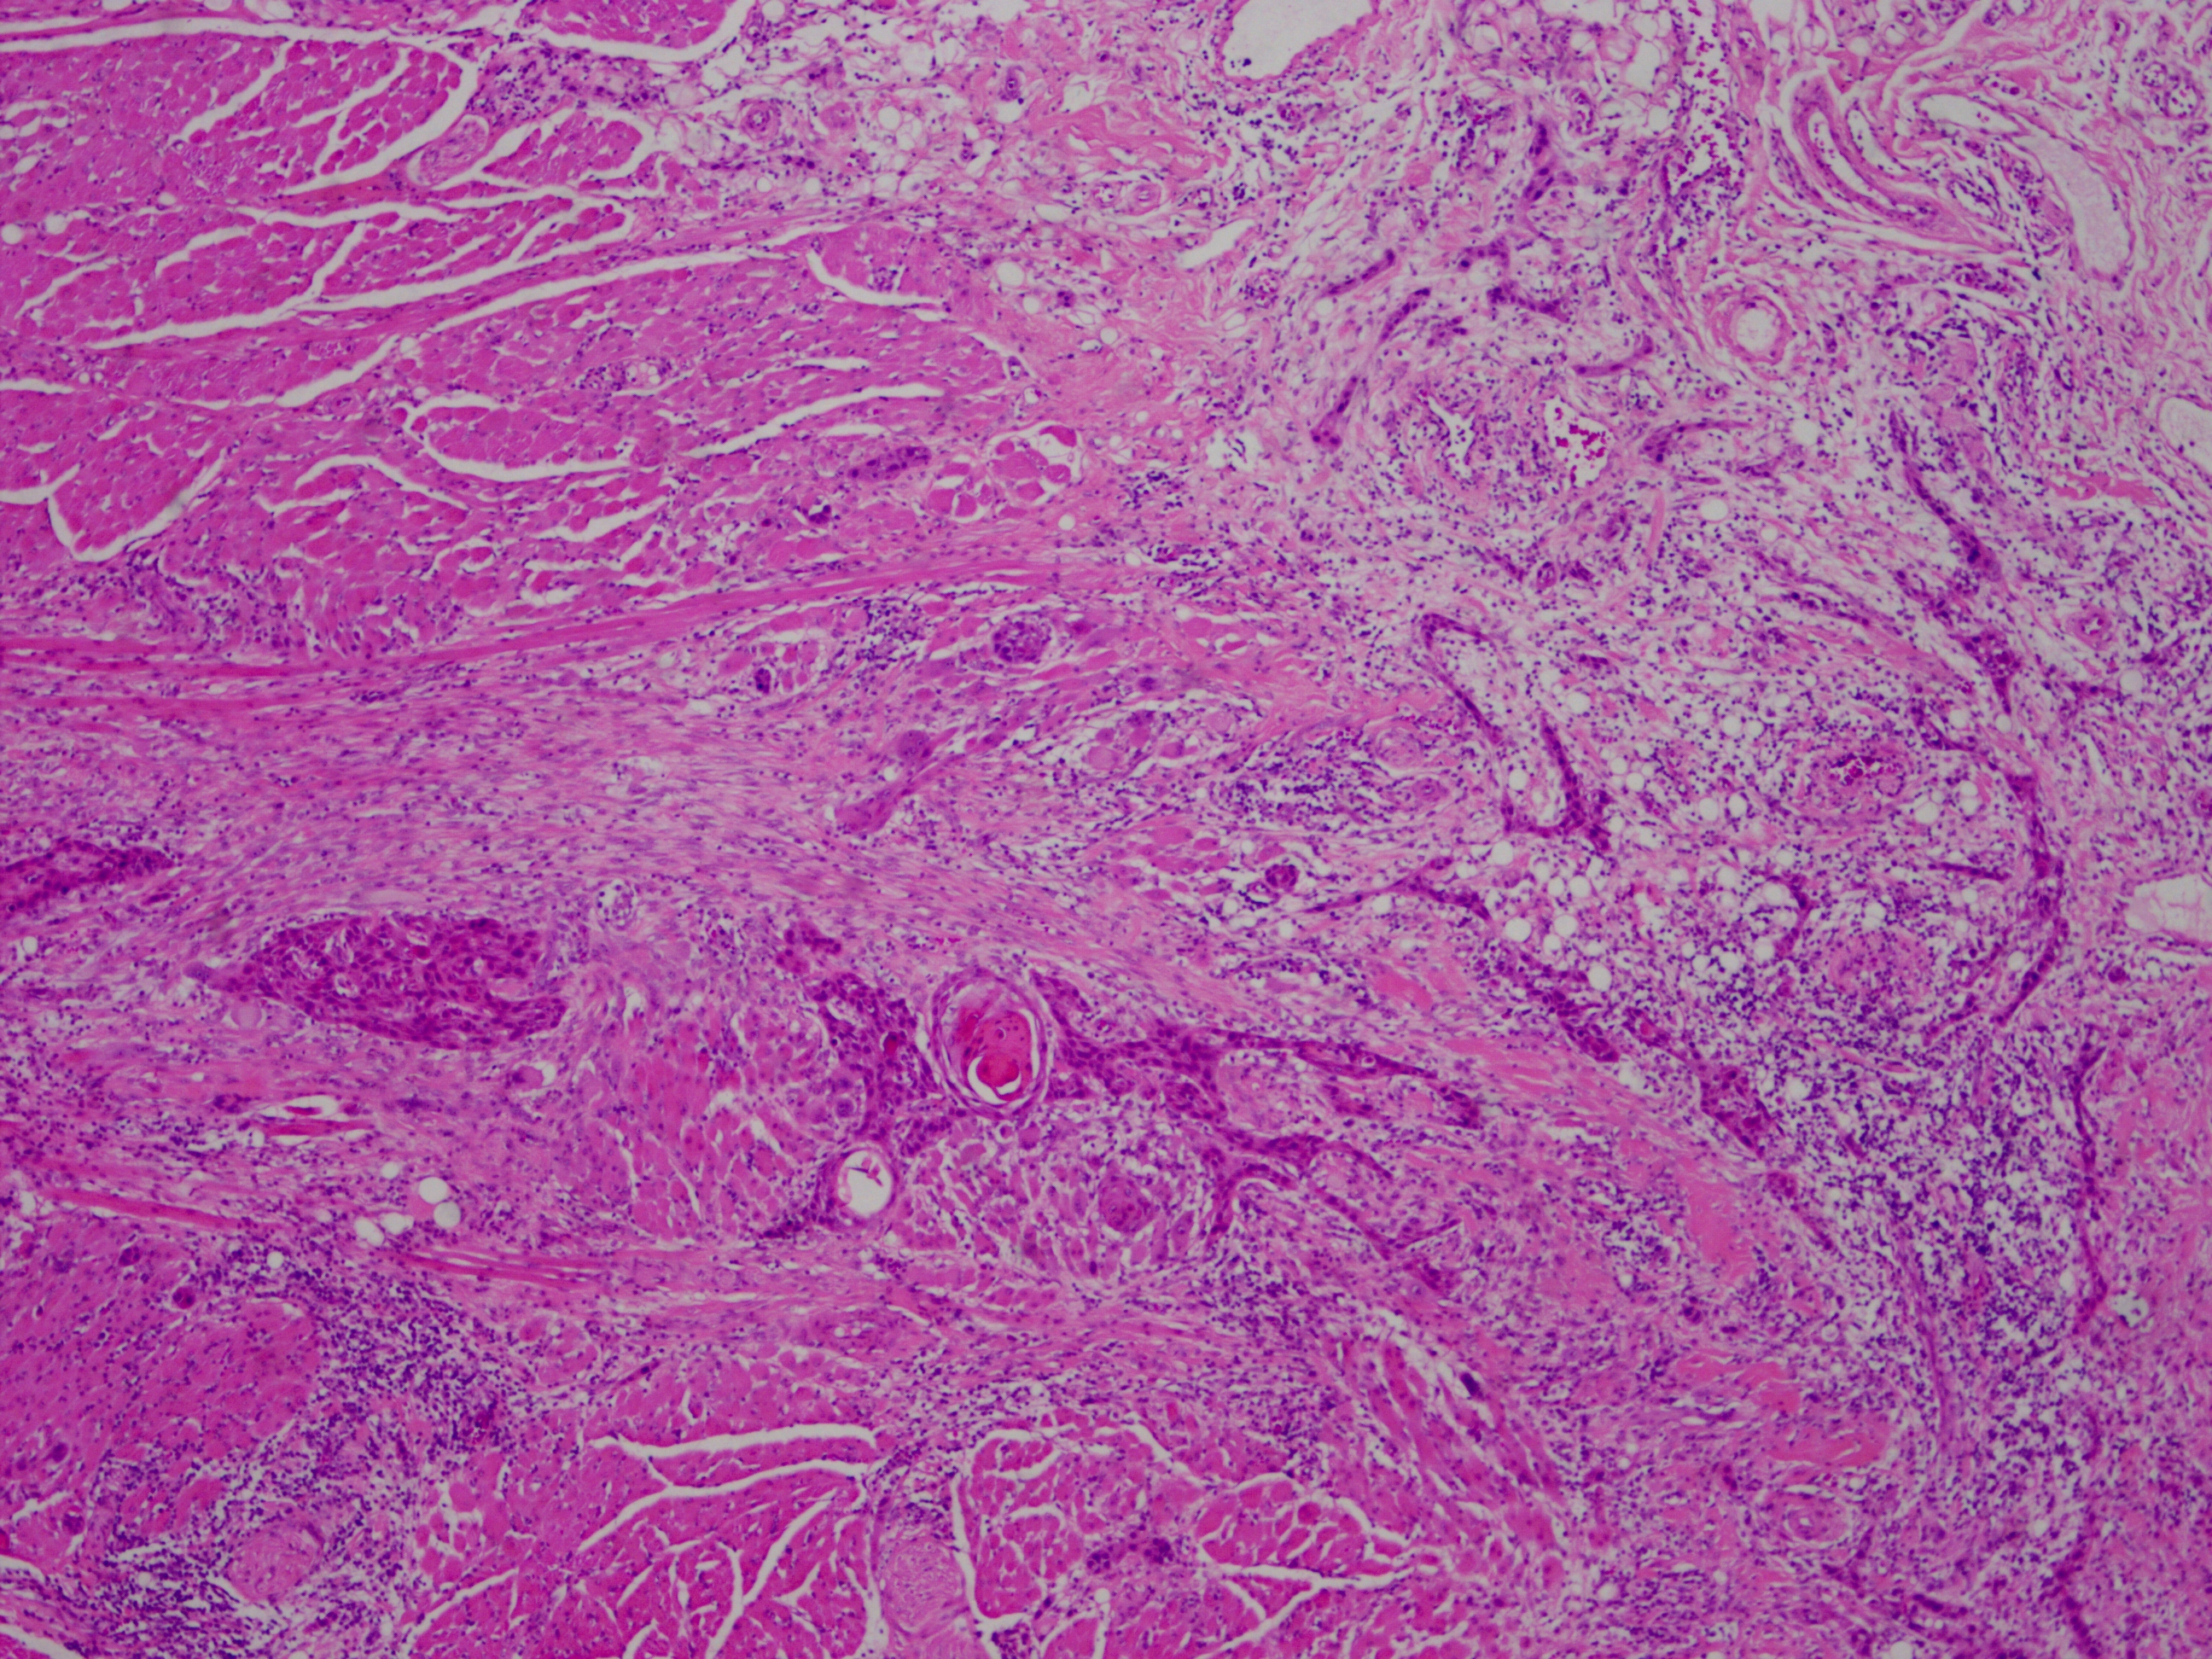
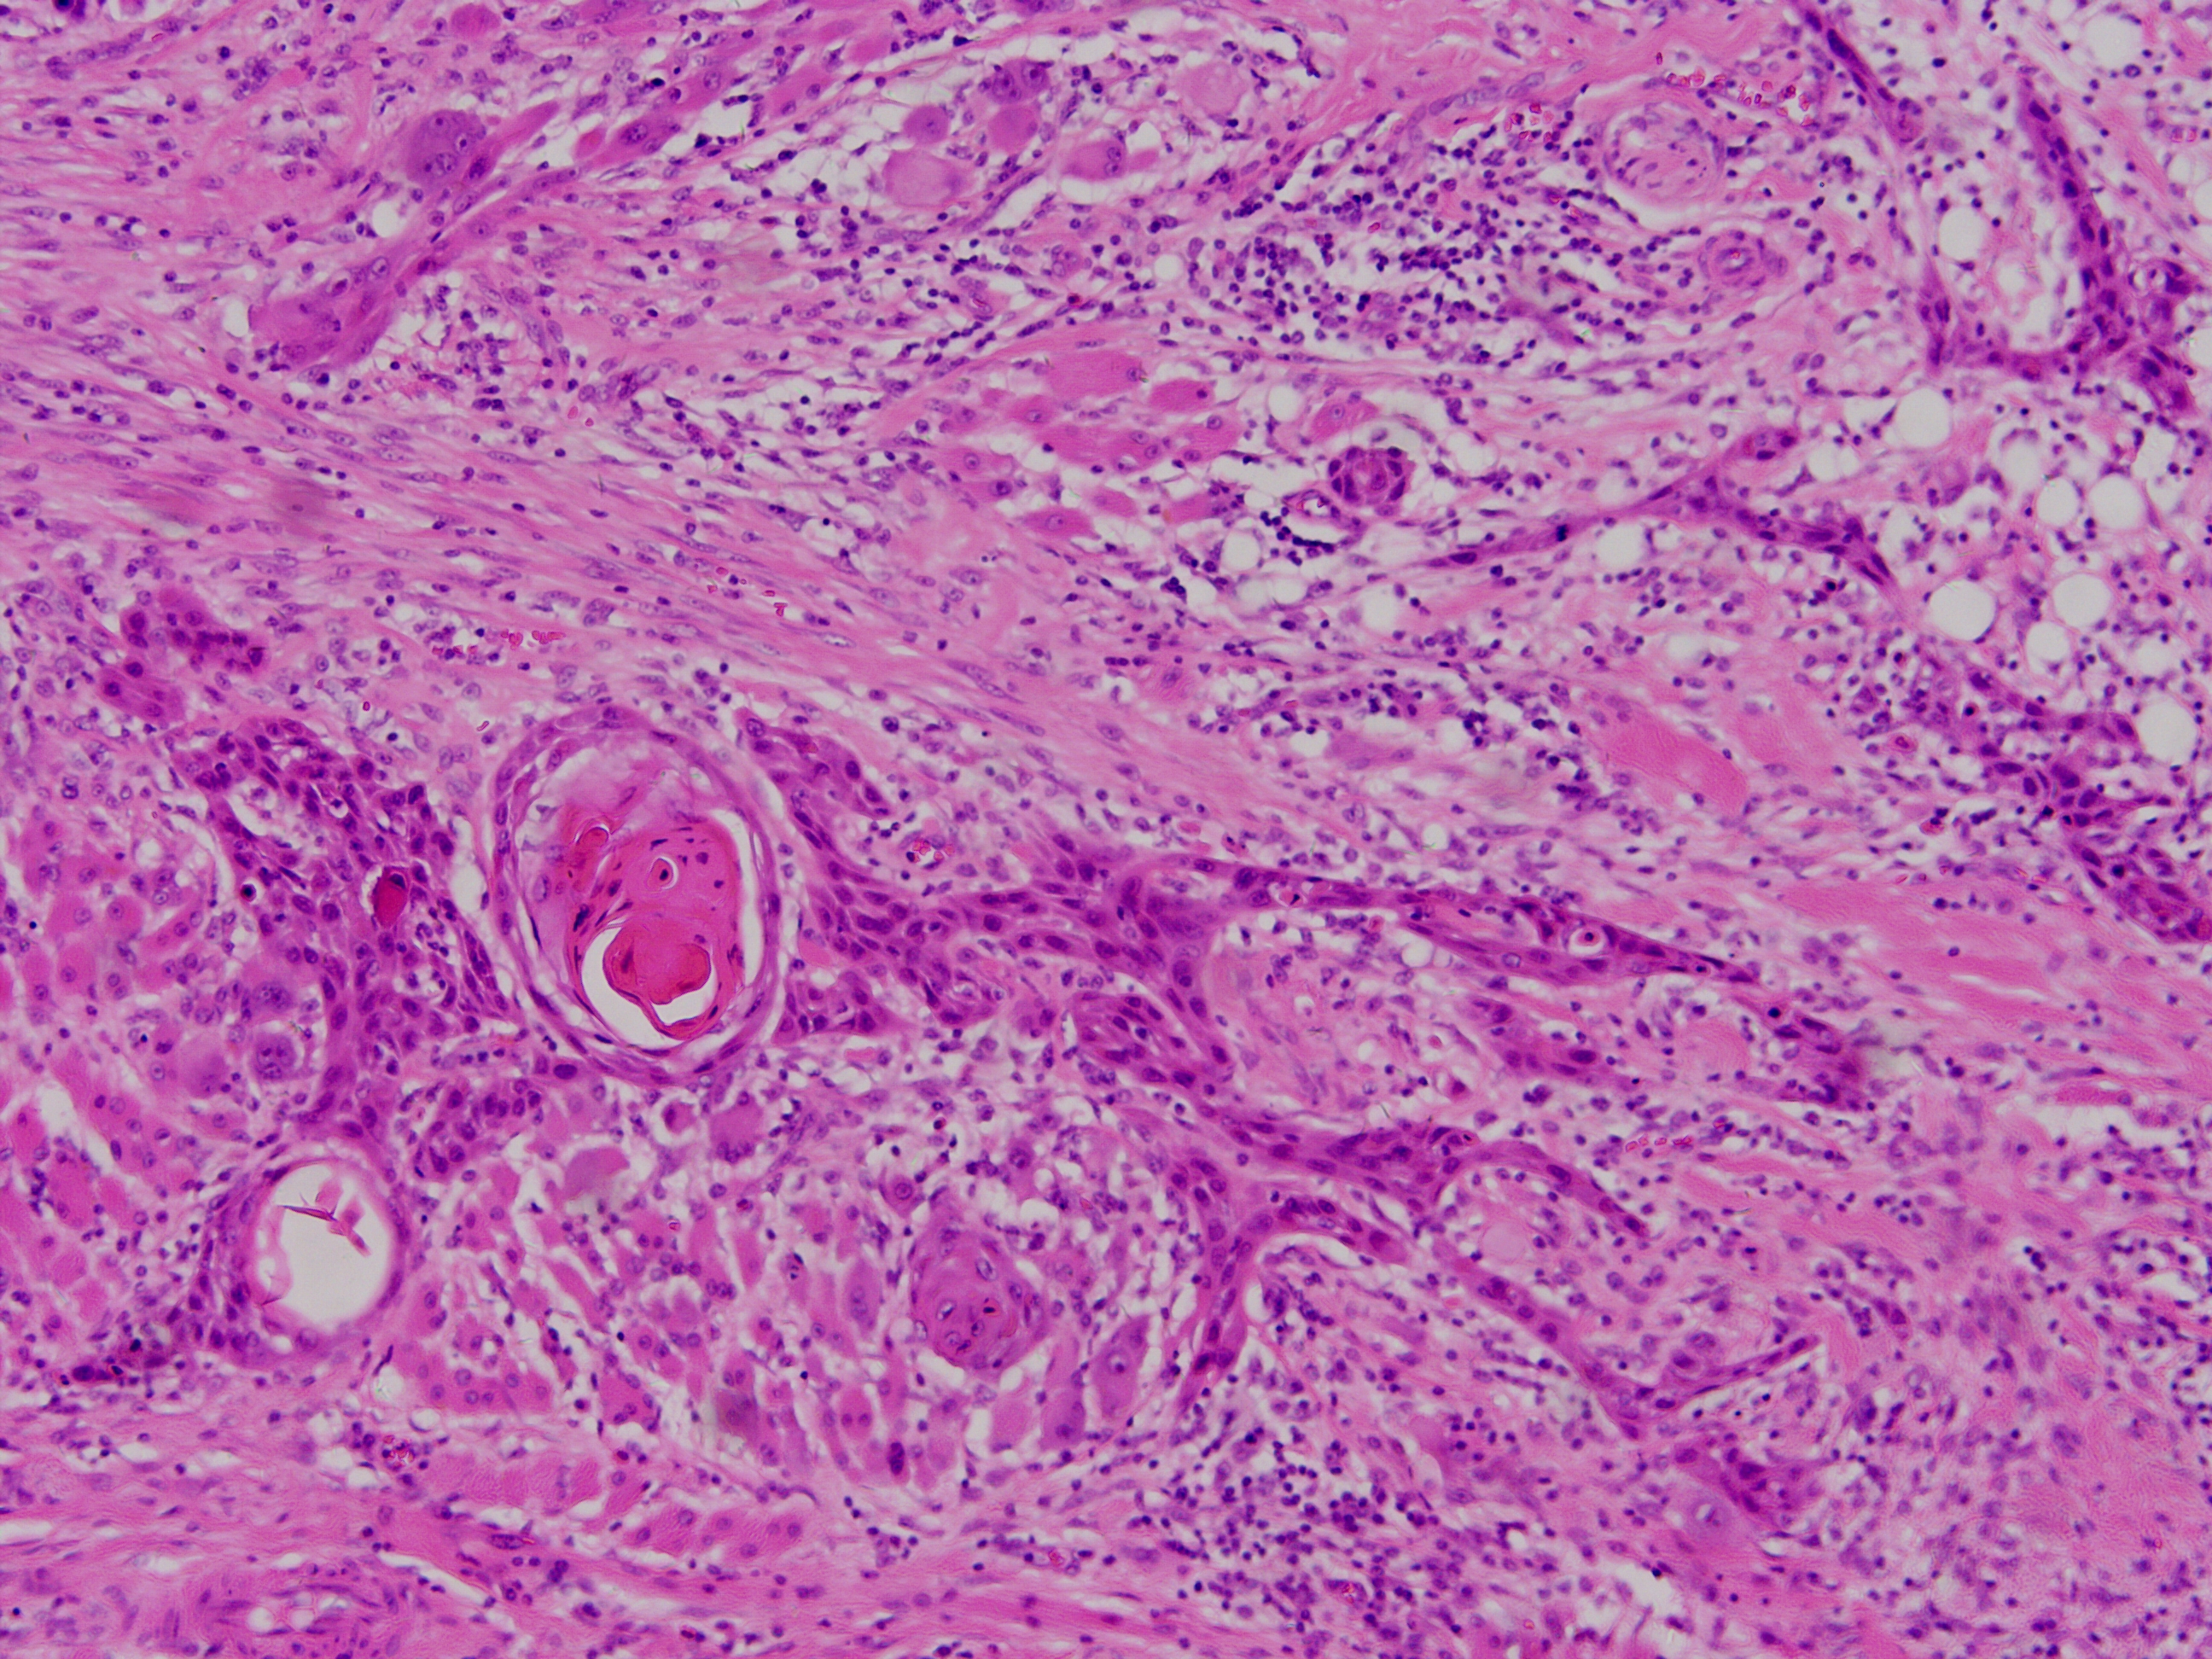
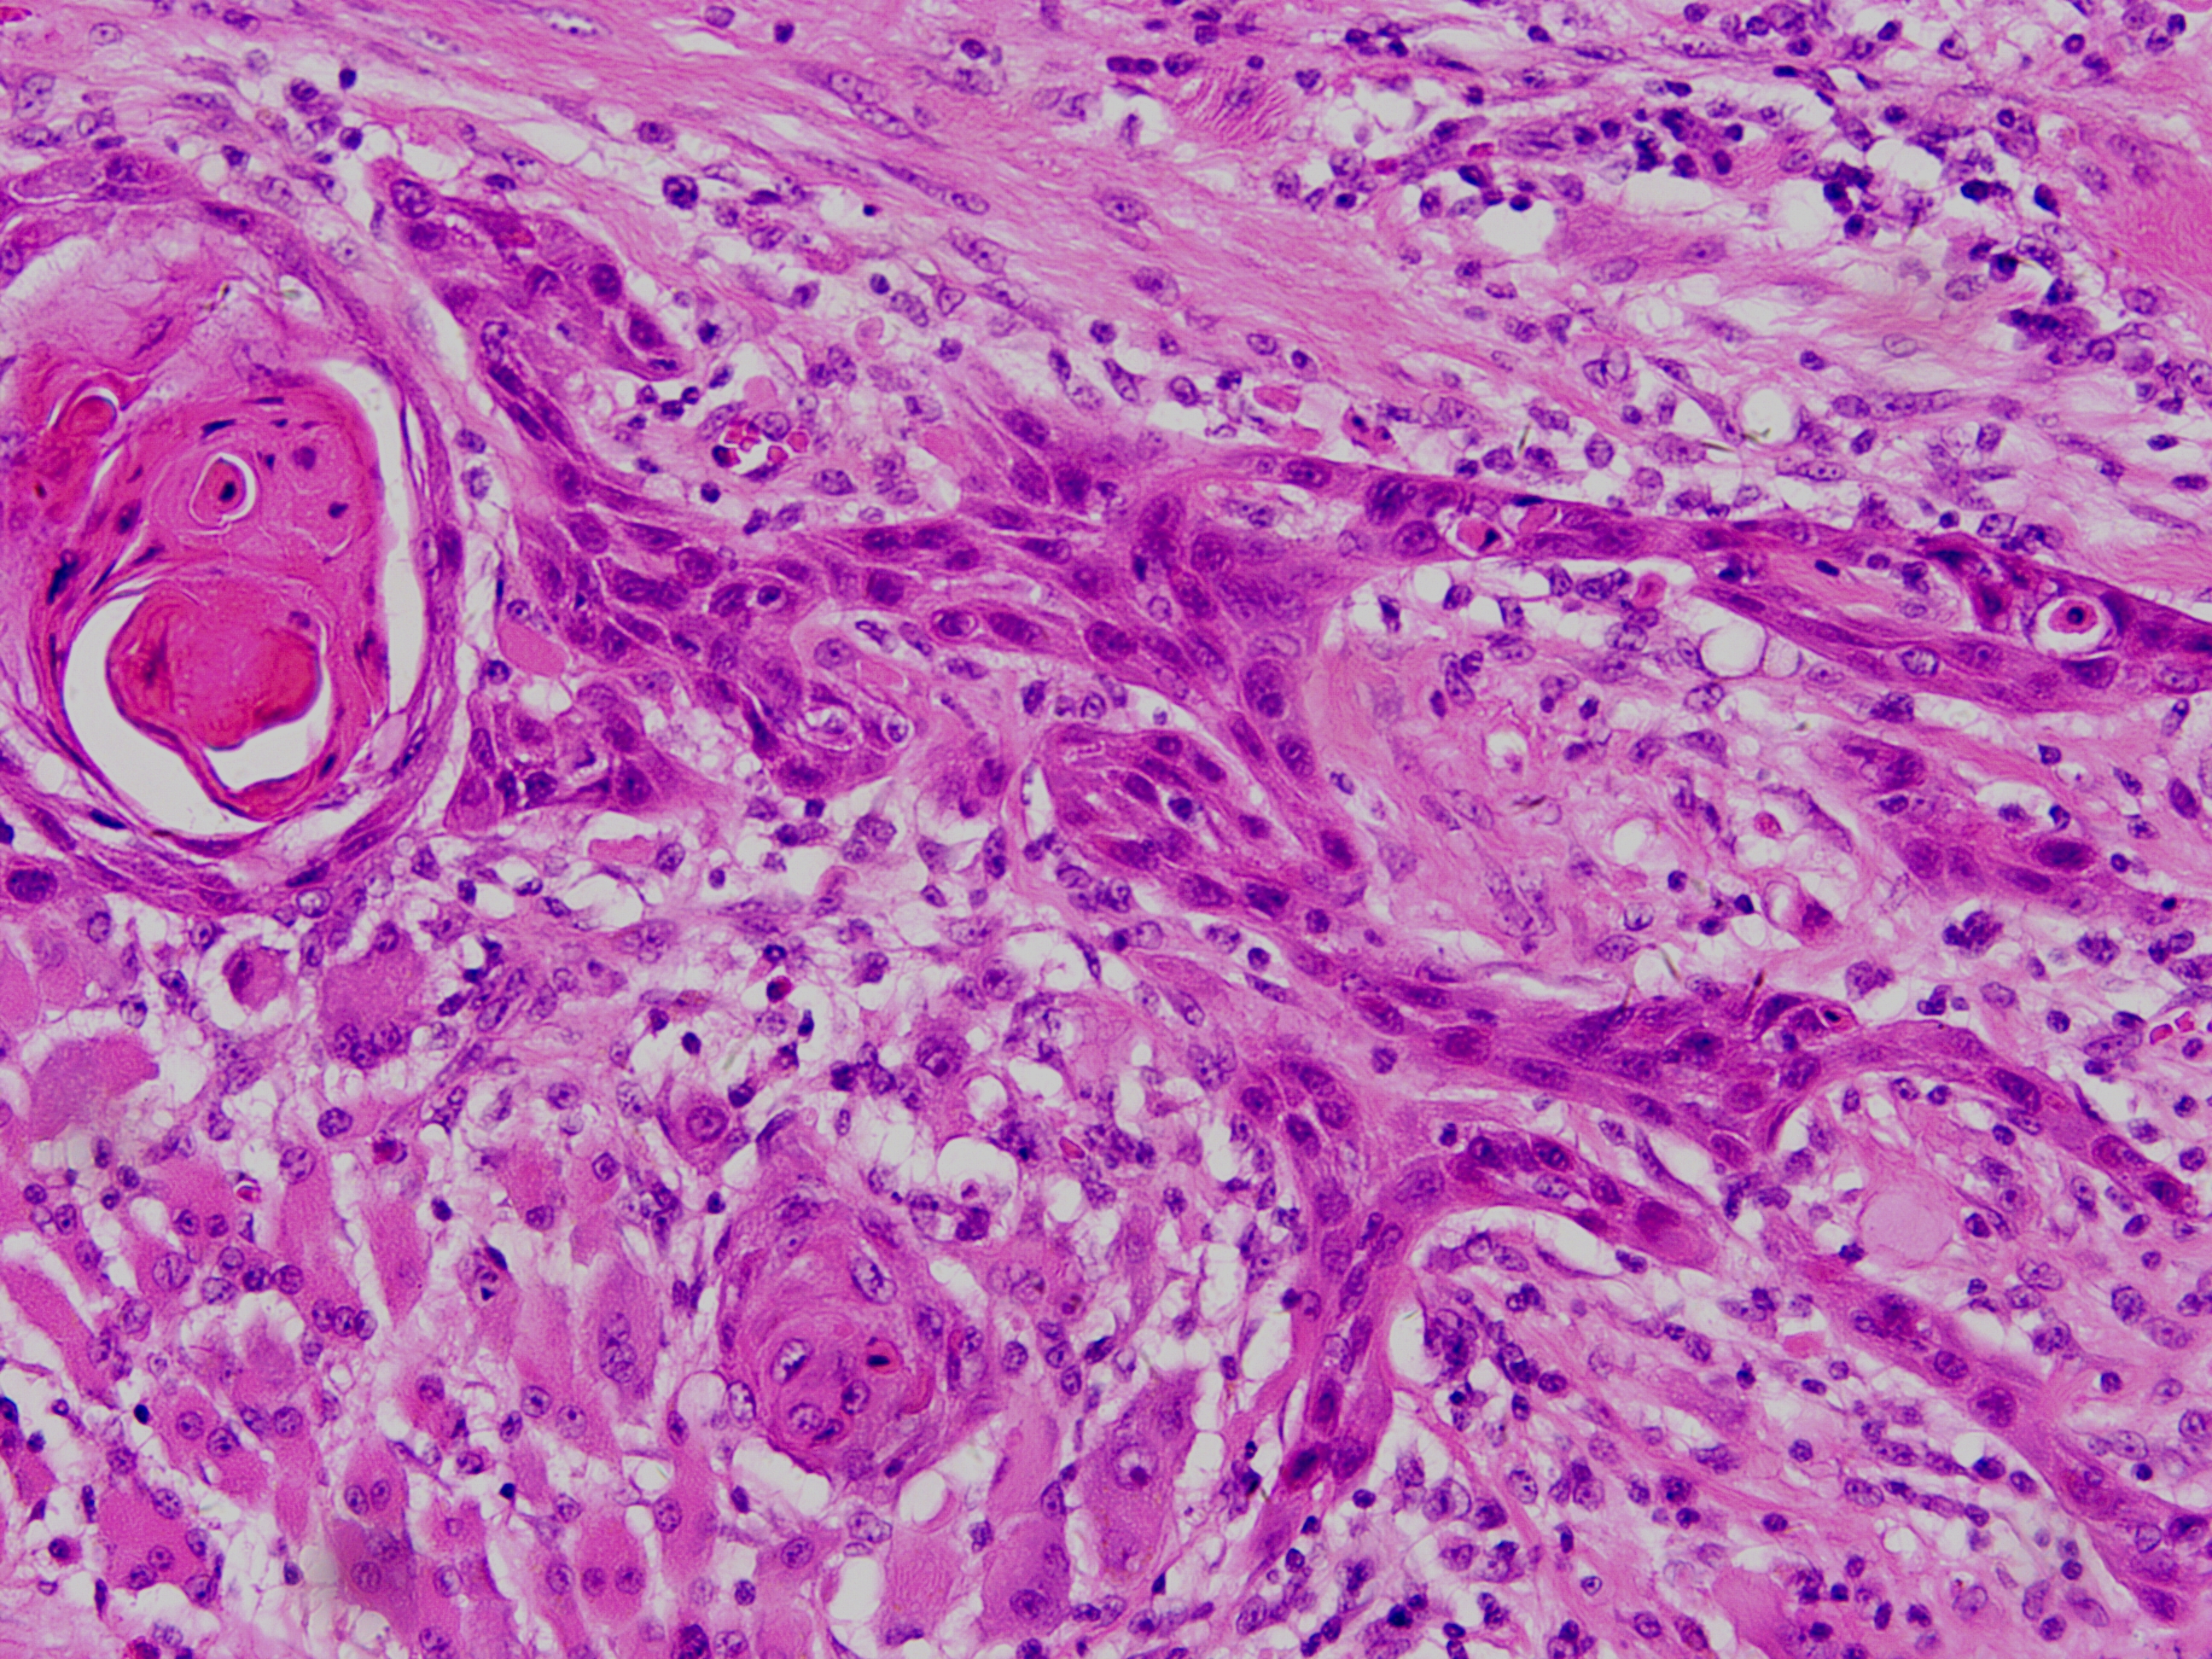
Hematoxylin and eosin section from the tongue, with the core of the tumor photographed through the microscope with objectives of 4×, 10× and 20×, in that order.
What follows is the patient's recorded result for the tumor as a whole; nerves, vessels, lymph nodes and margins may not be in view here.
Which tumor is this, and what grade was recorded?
Squamous cell carcinoma (SCC), moderately differentiated.
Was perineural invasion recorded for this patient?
No.
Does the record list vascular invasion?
No, none was recorded.
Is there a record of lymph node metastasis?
Yes, this was recorded.
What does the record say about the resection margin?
Clear of tumor.